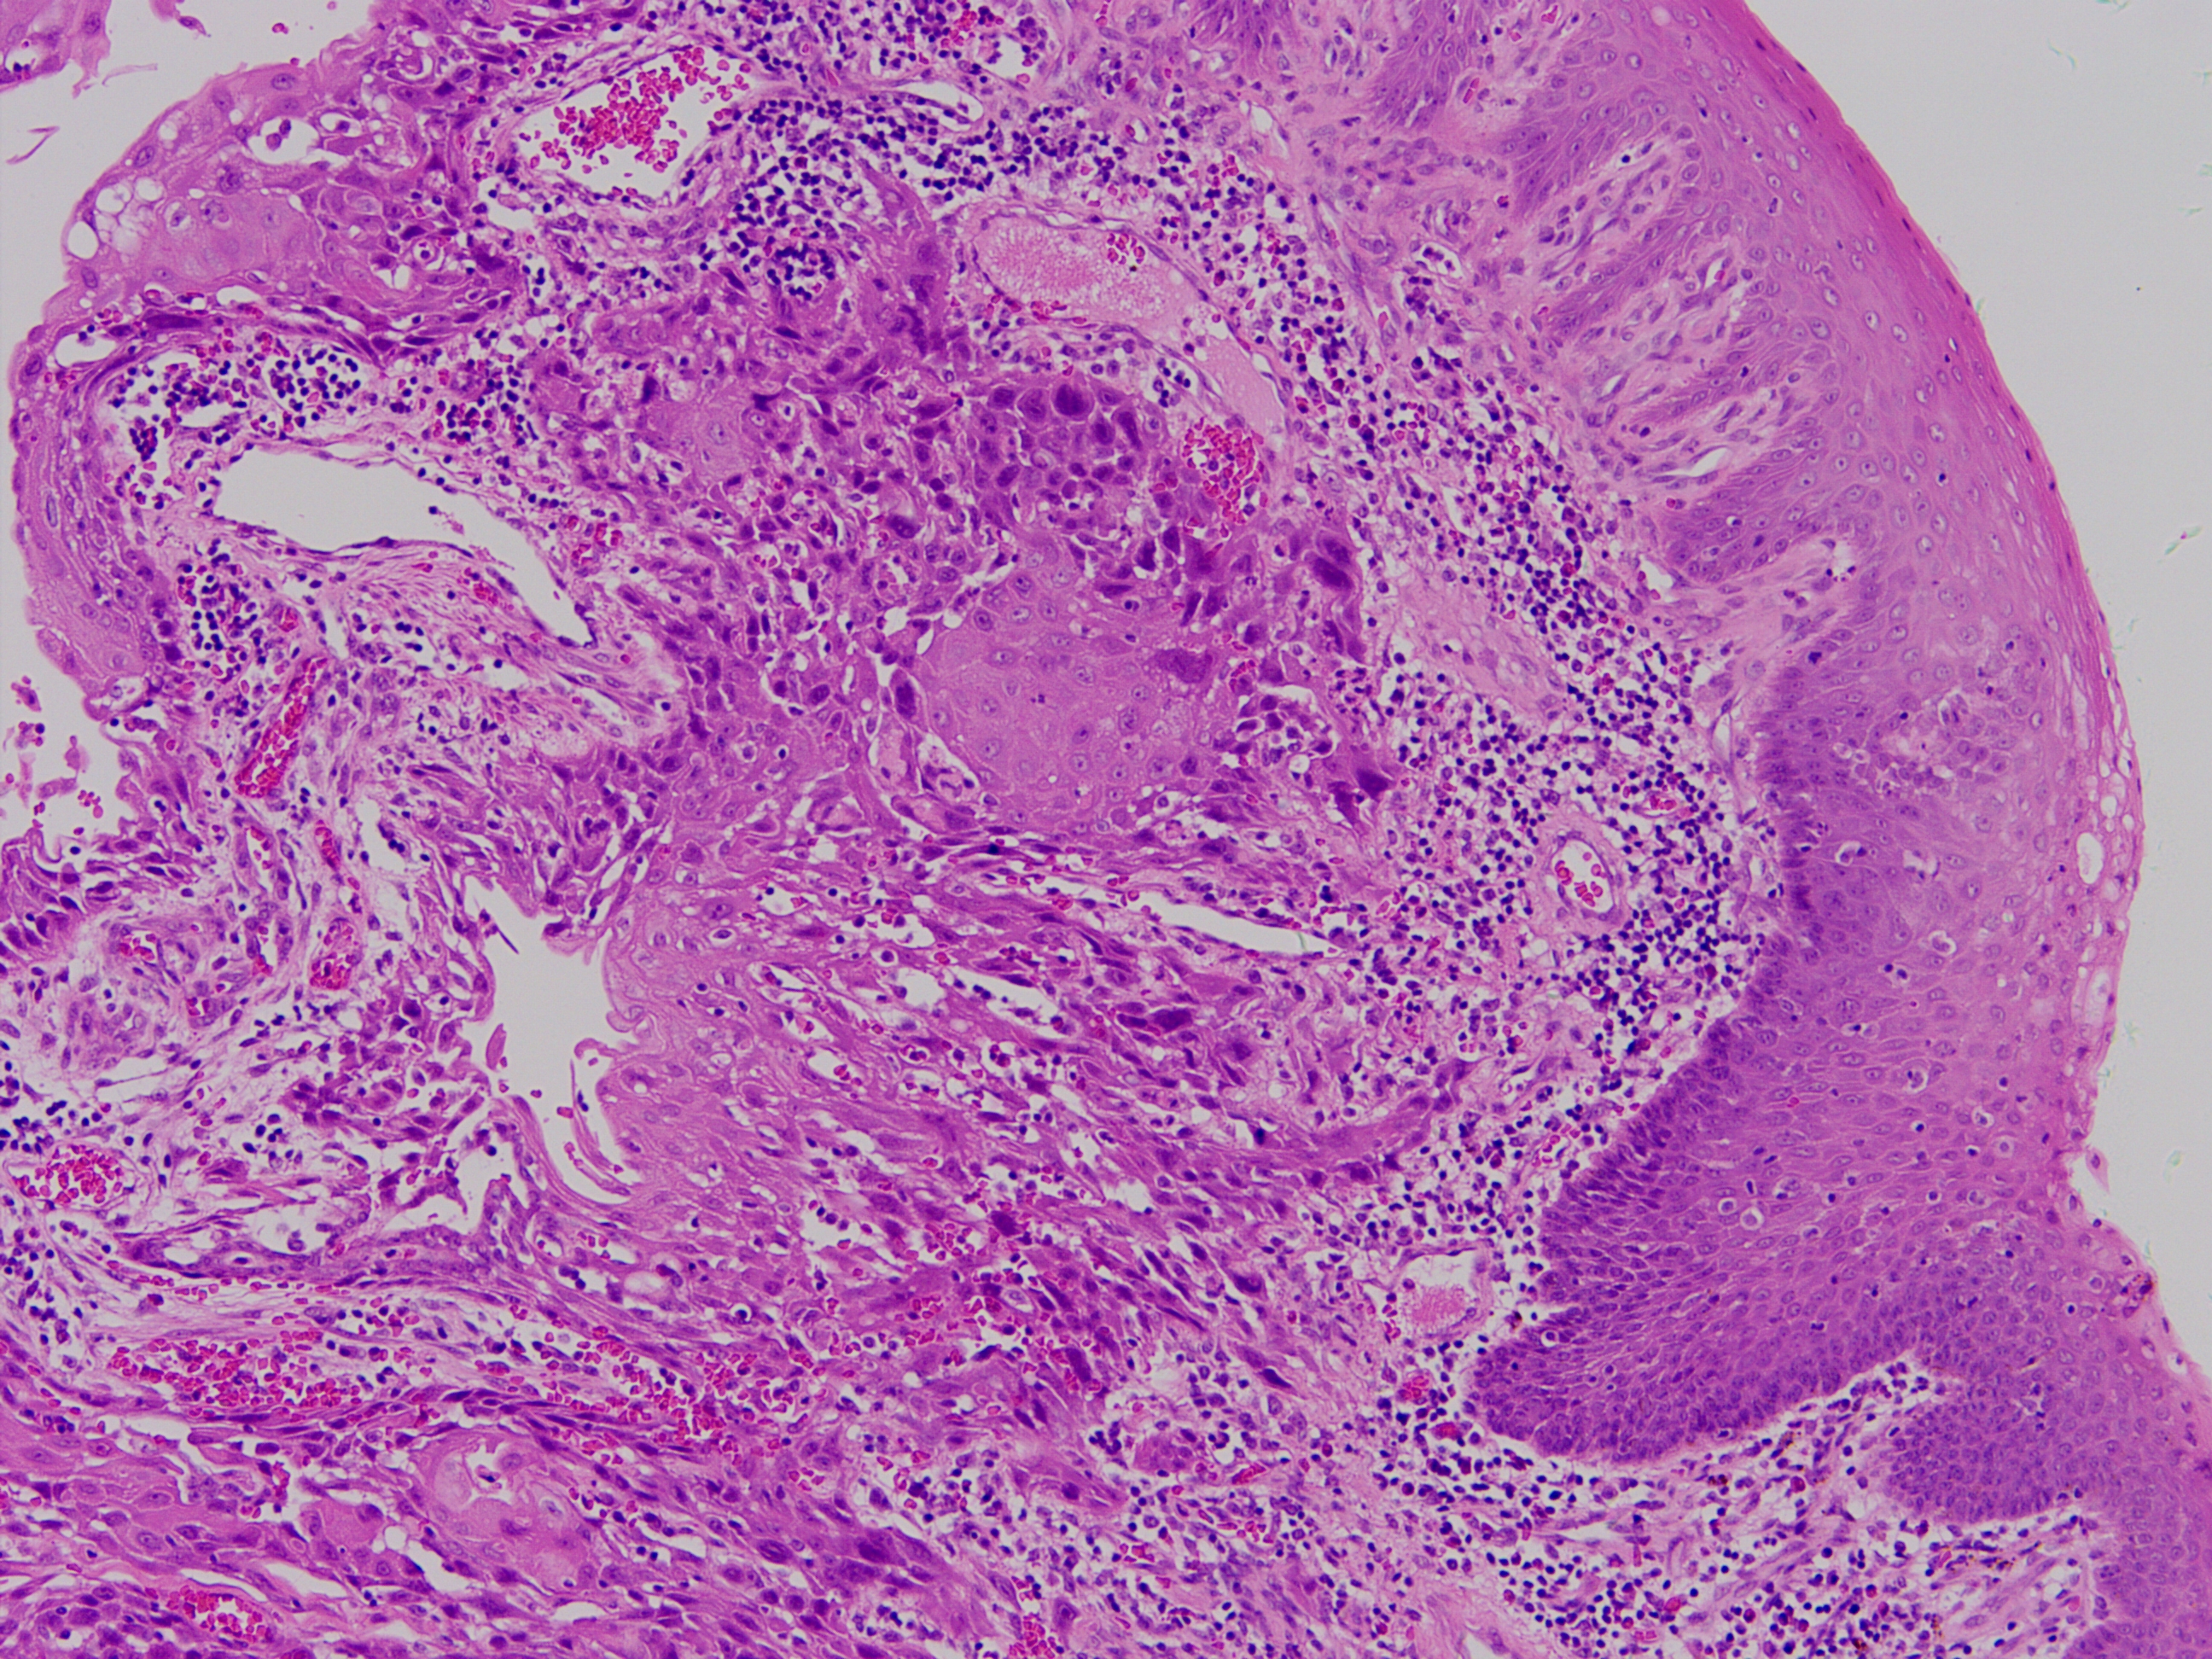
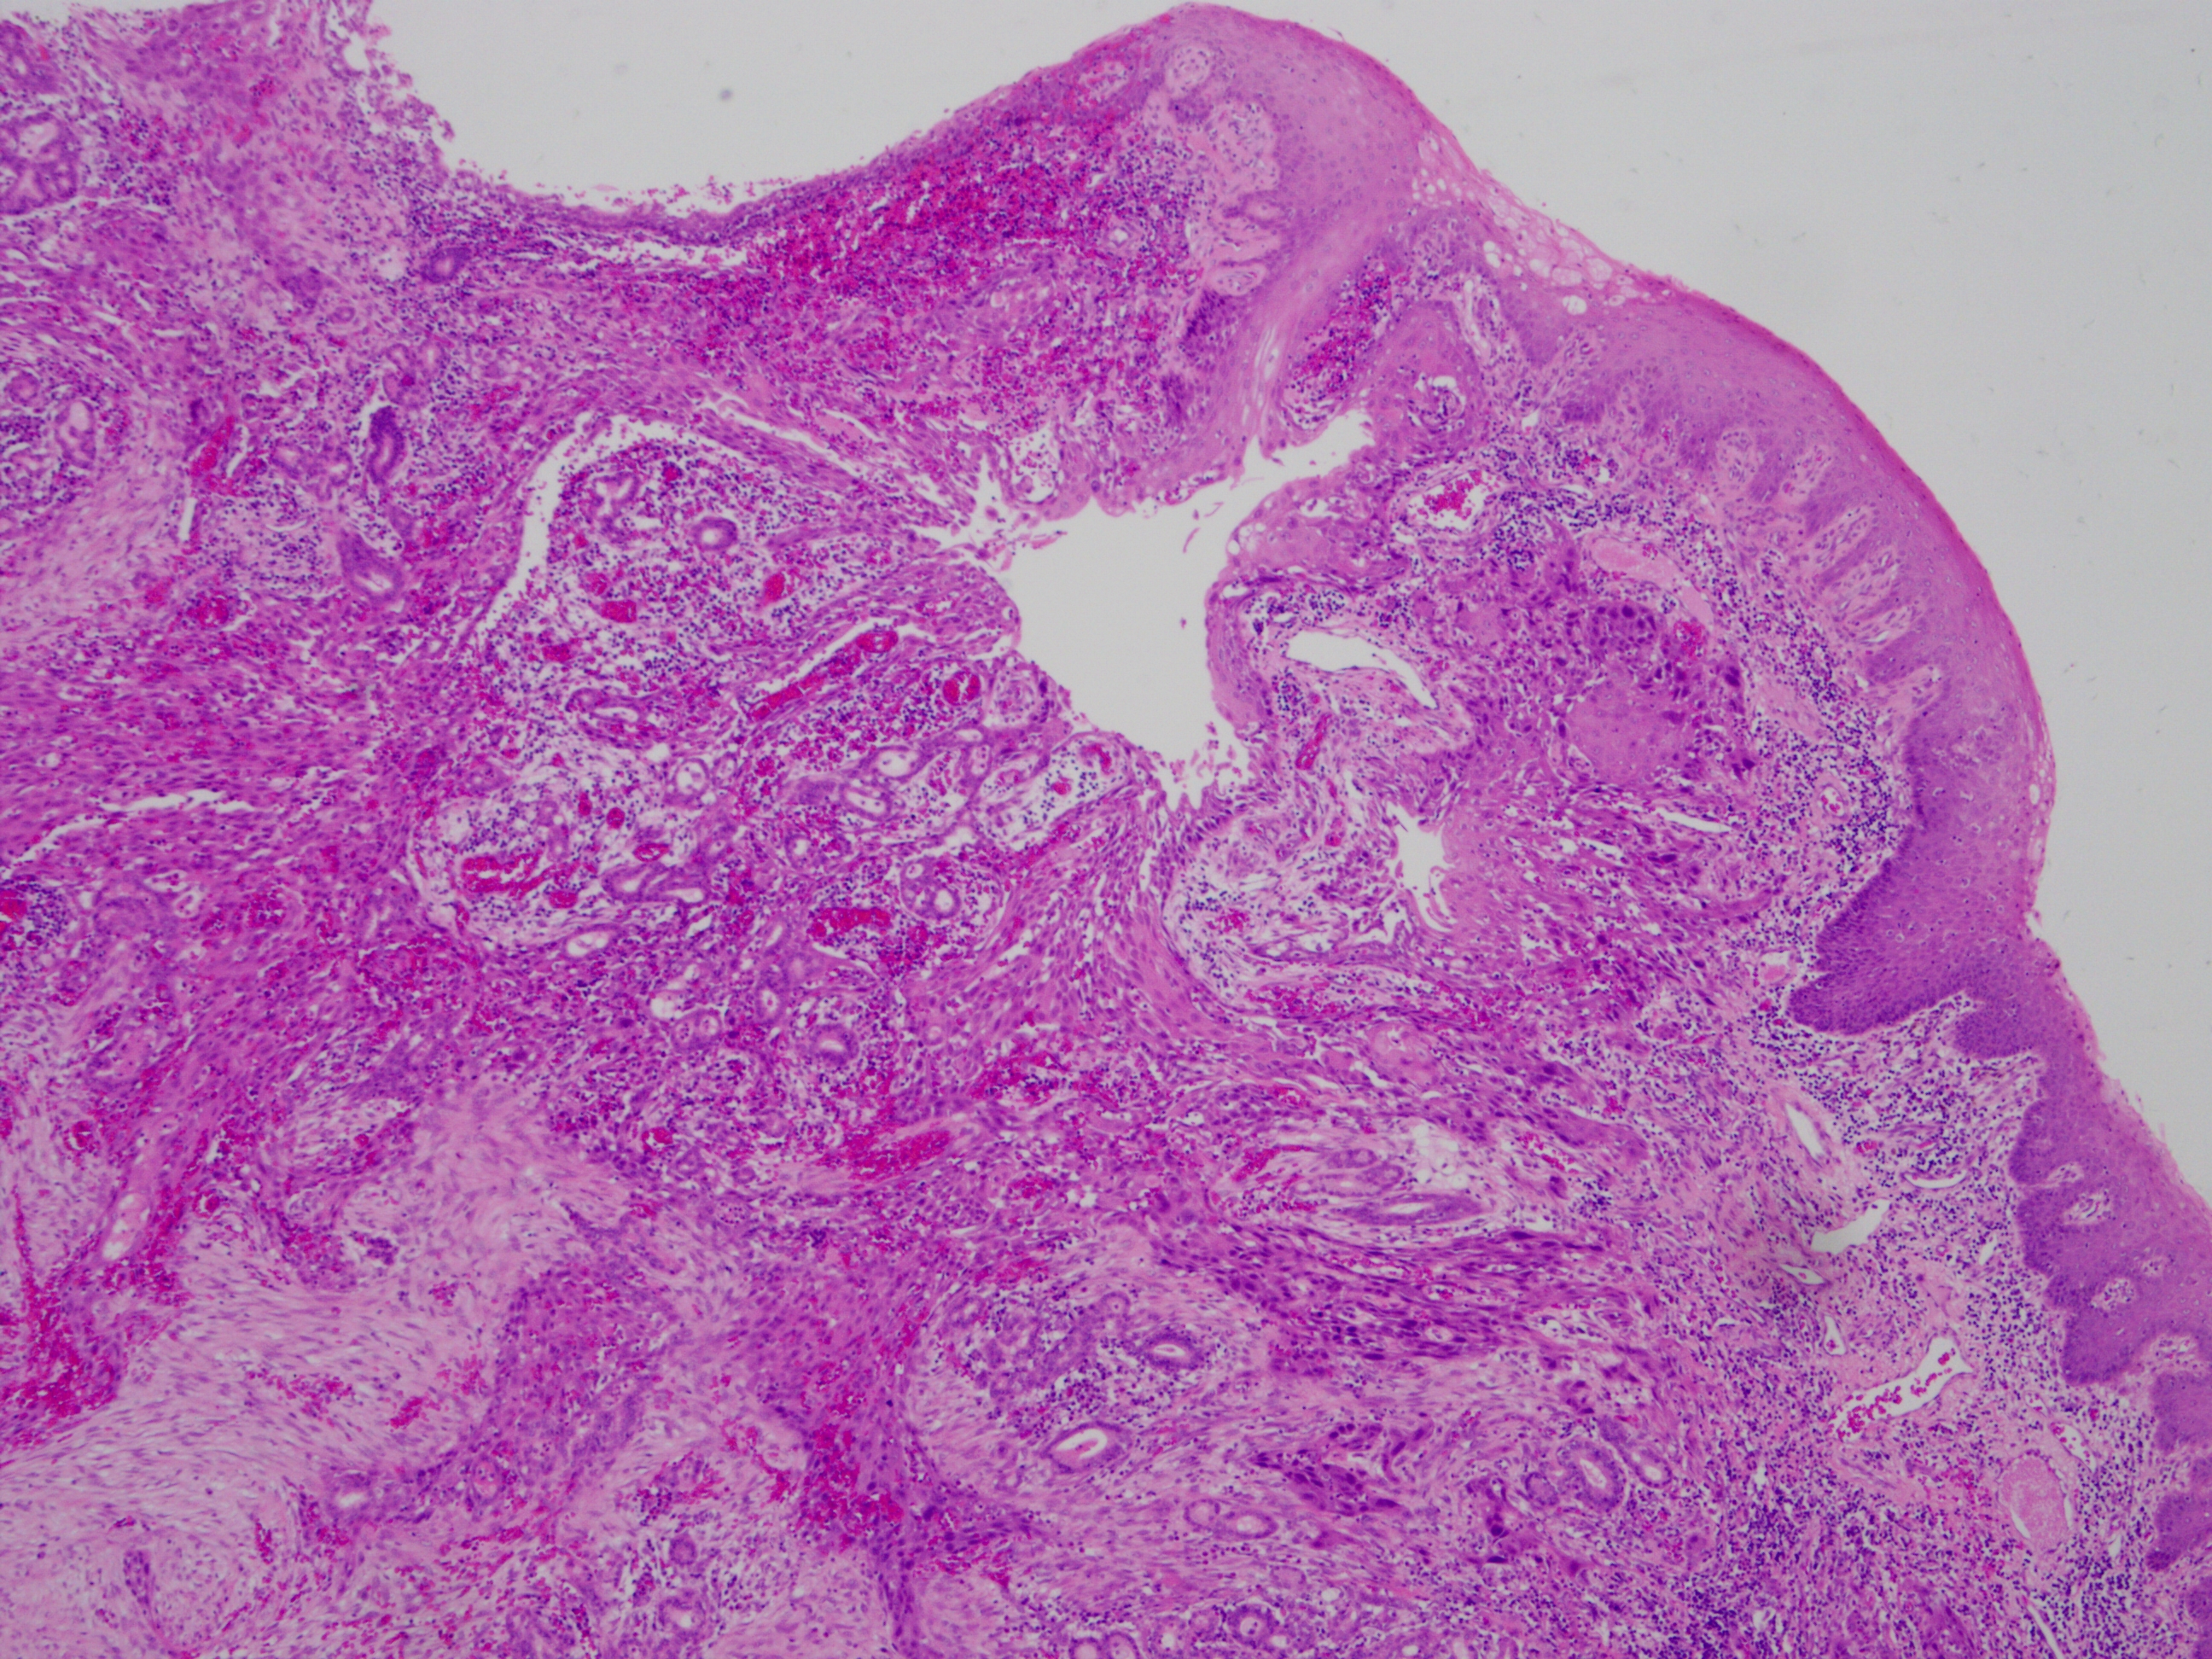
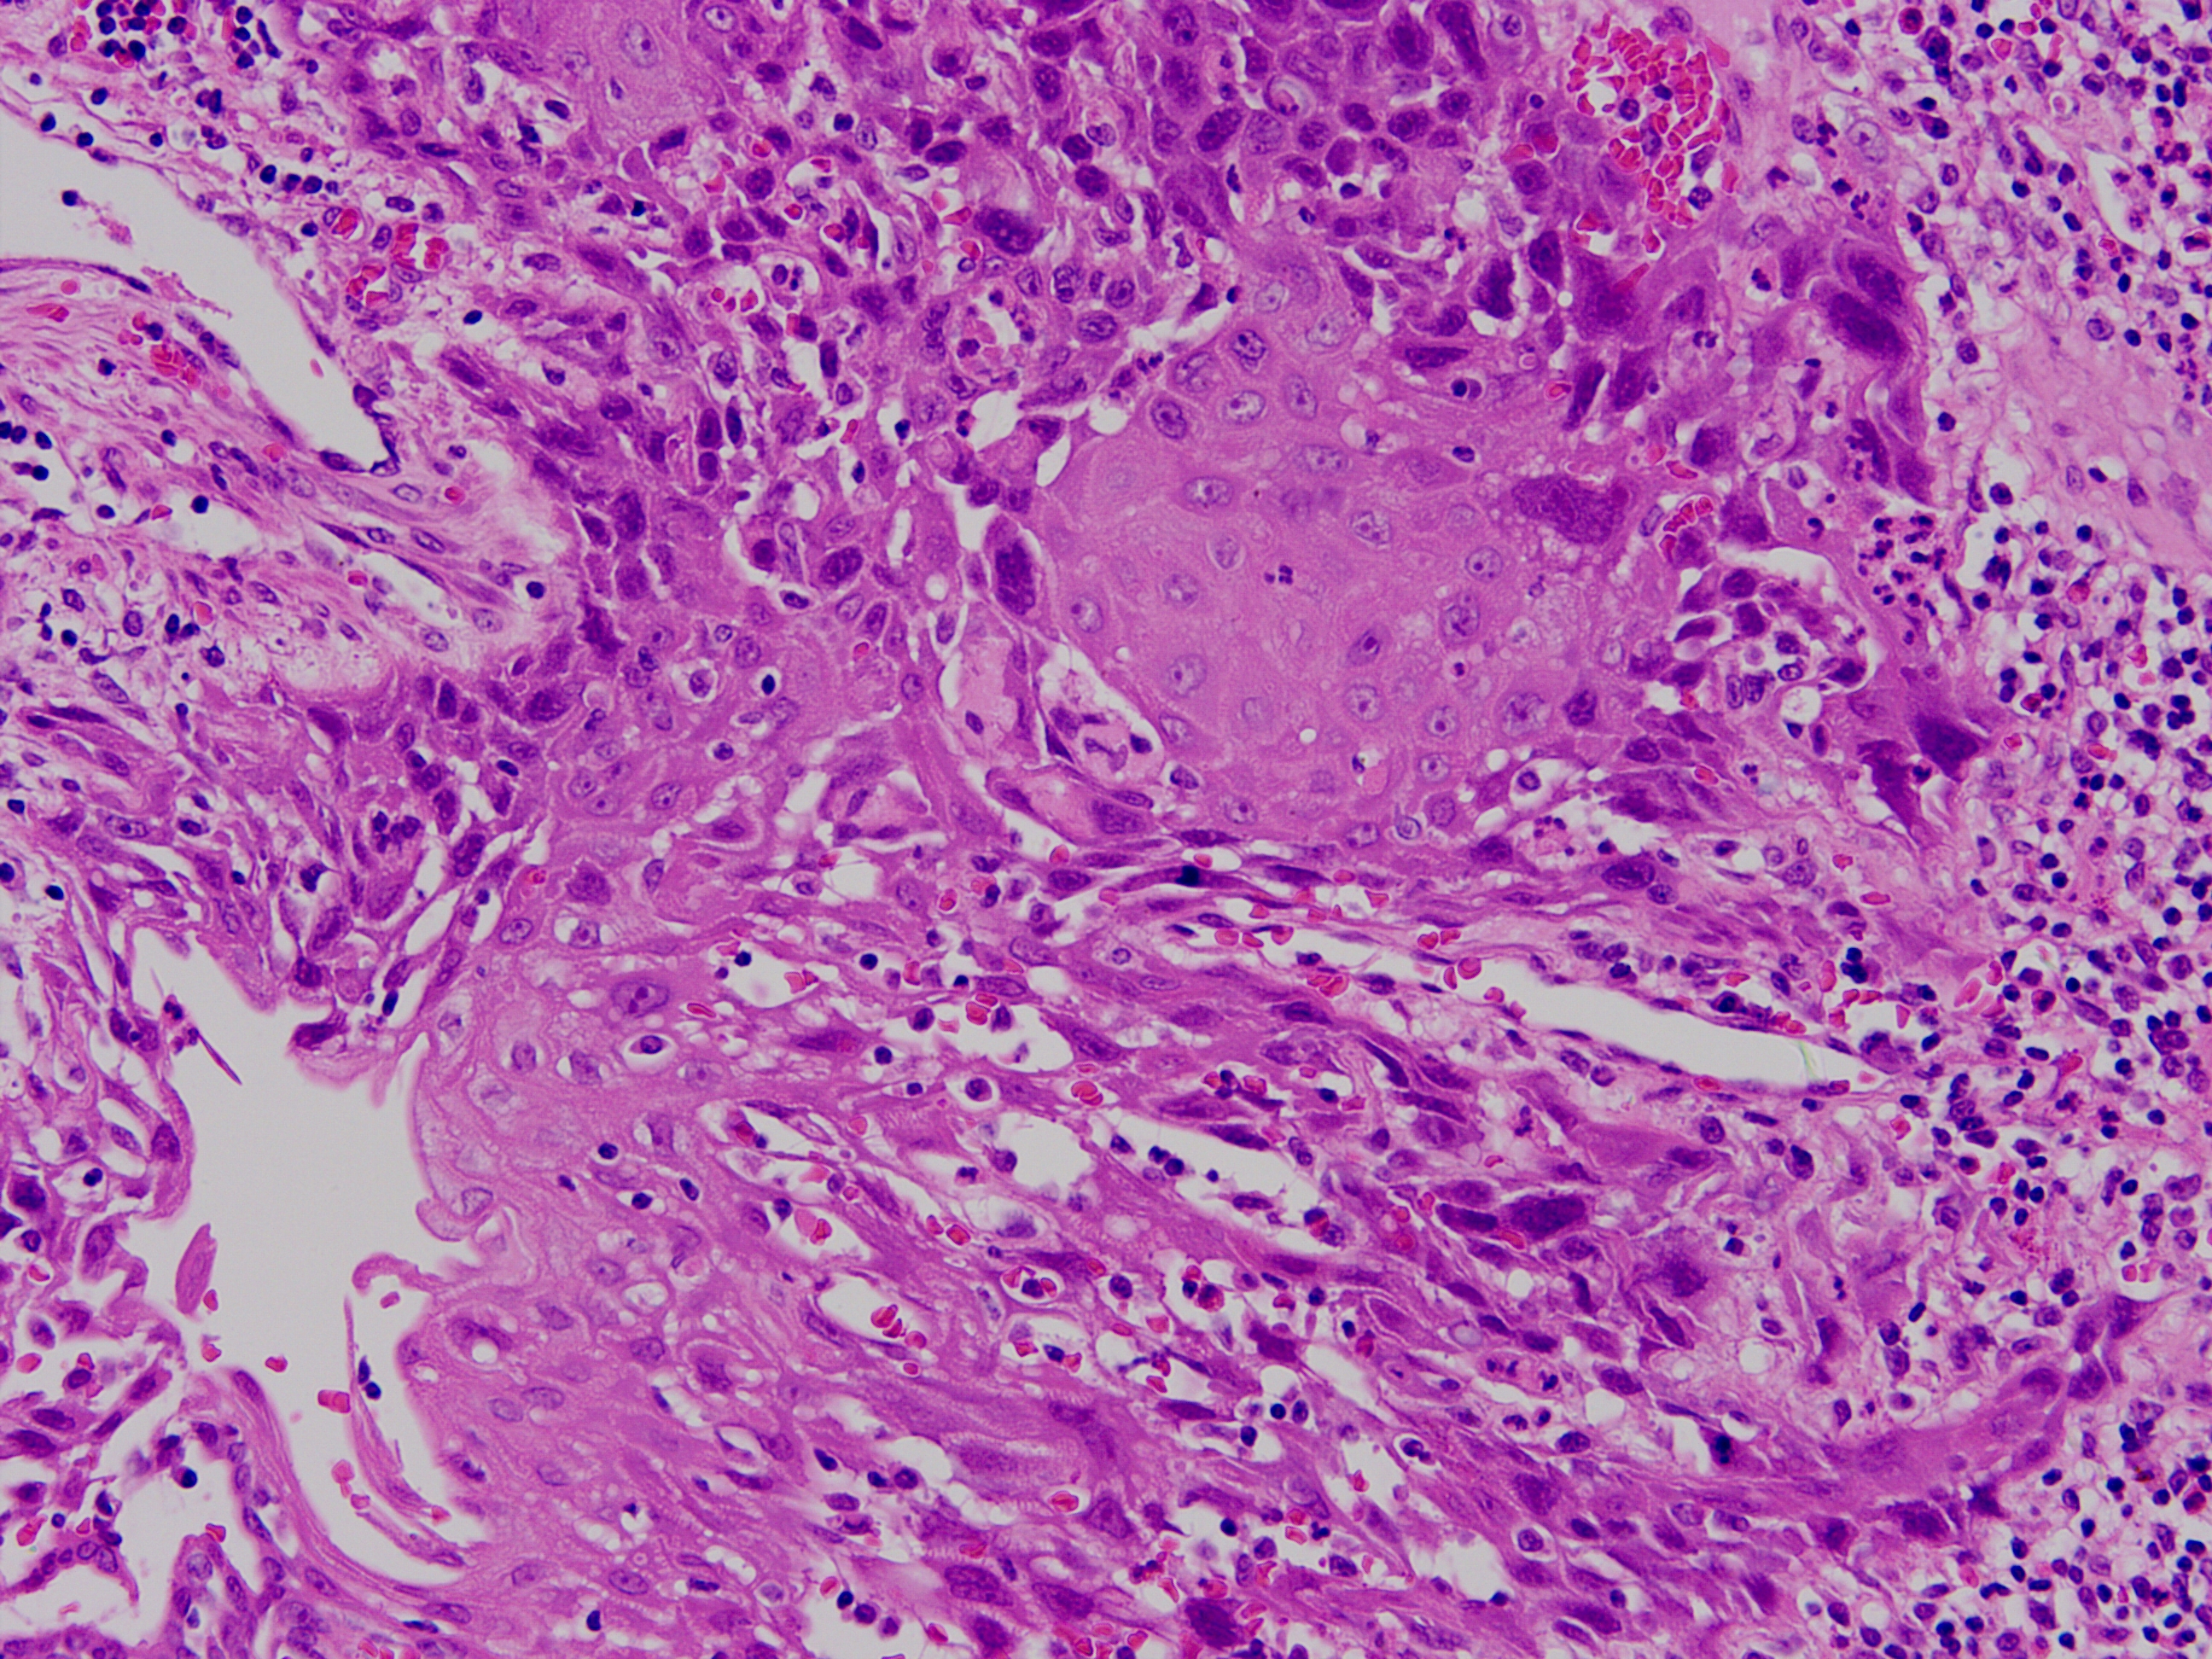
H&E-stained tissue from a patient who had surgery for a lesion of the tongue. The photos show the tumor at ×100, ×40 and ×200, in that order.
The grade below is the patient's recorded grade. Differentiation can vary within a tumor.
{
  "diagnosis": "squamous cell carcinoma",
  "differentiation": "moderately differentiated"
}